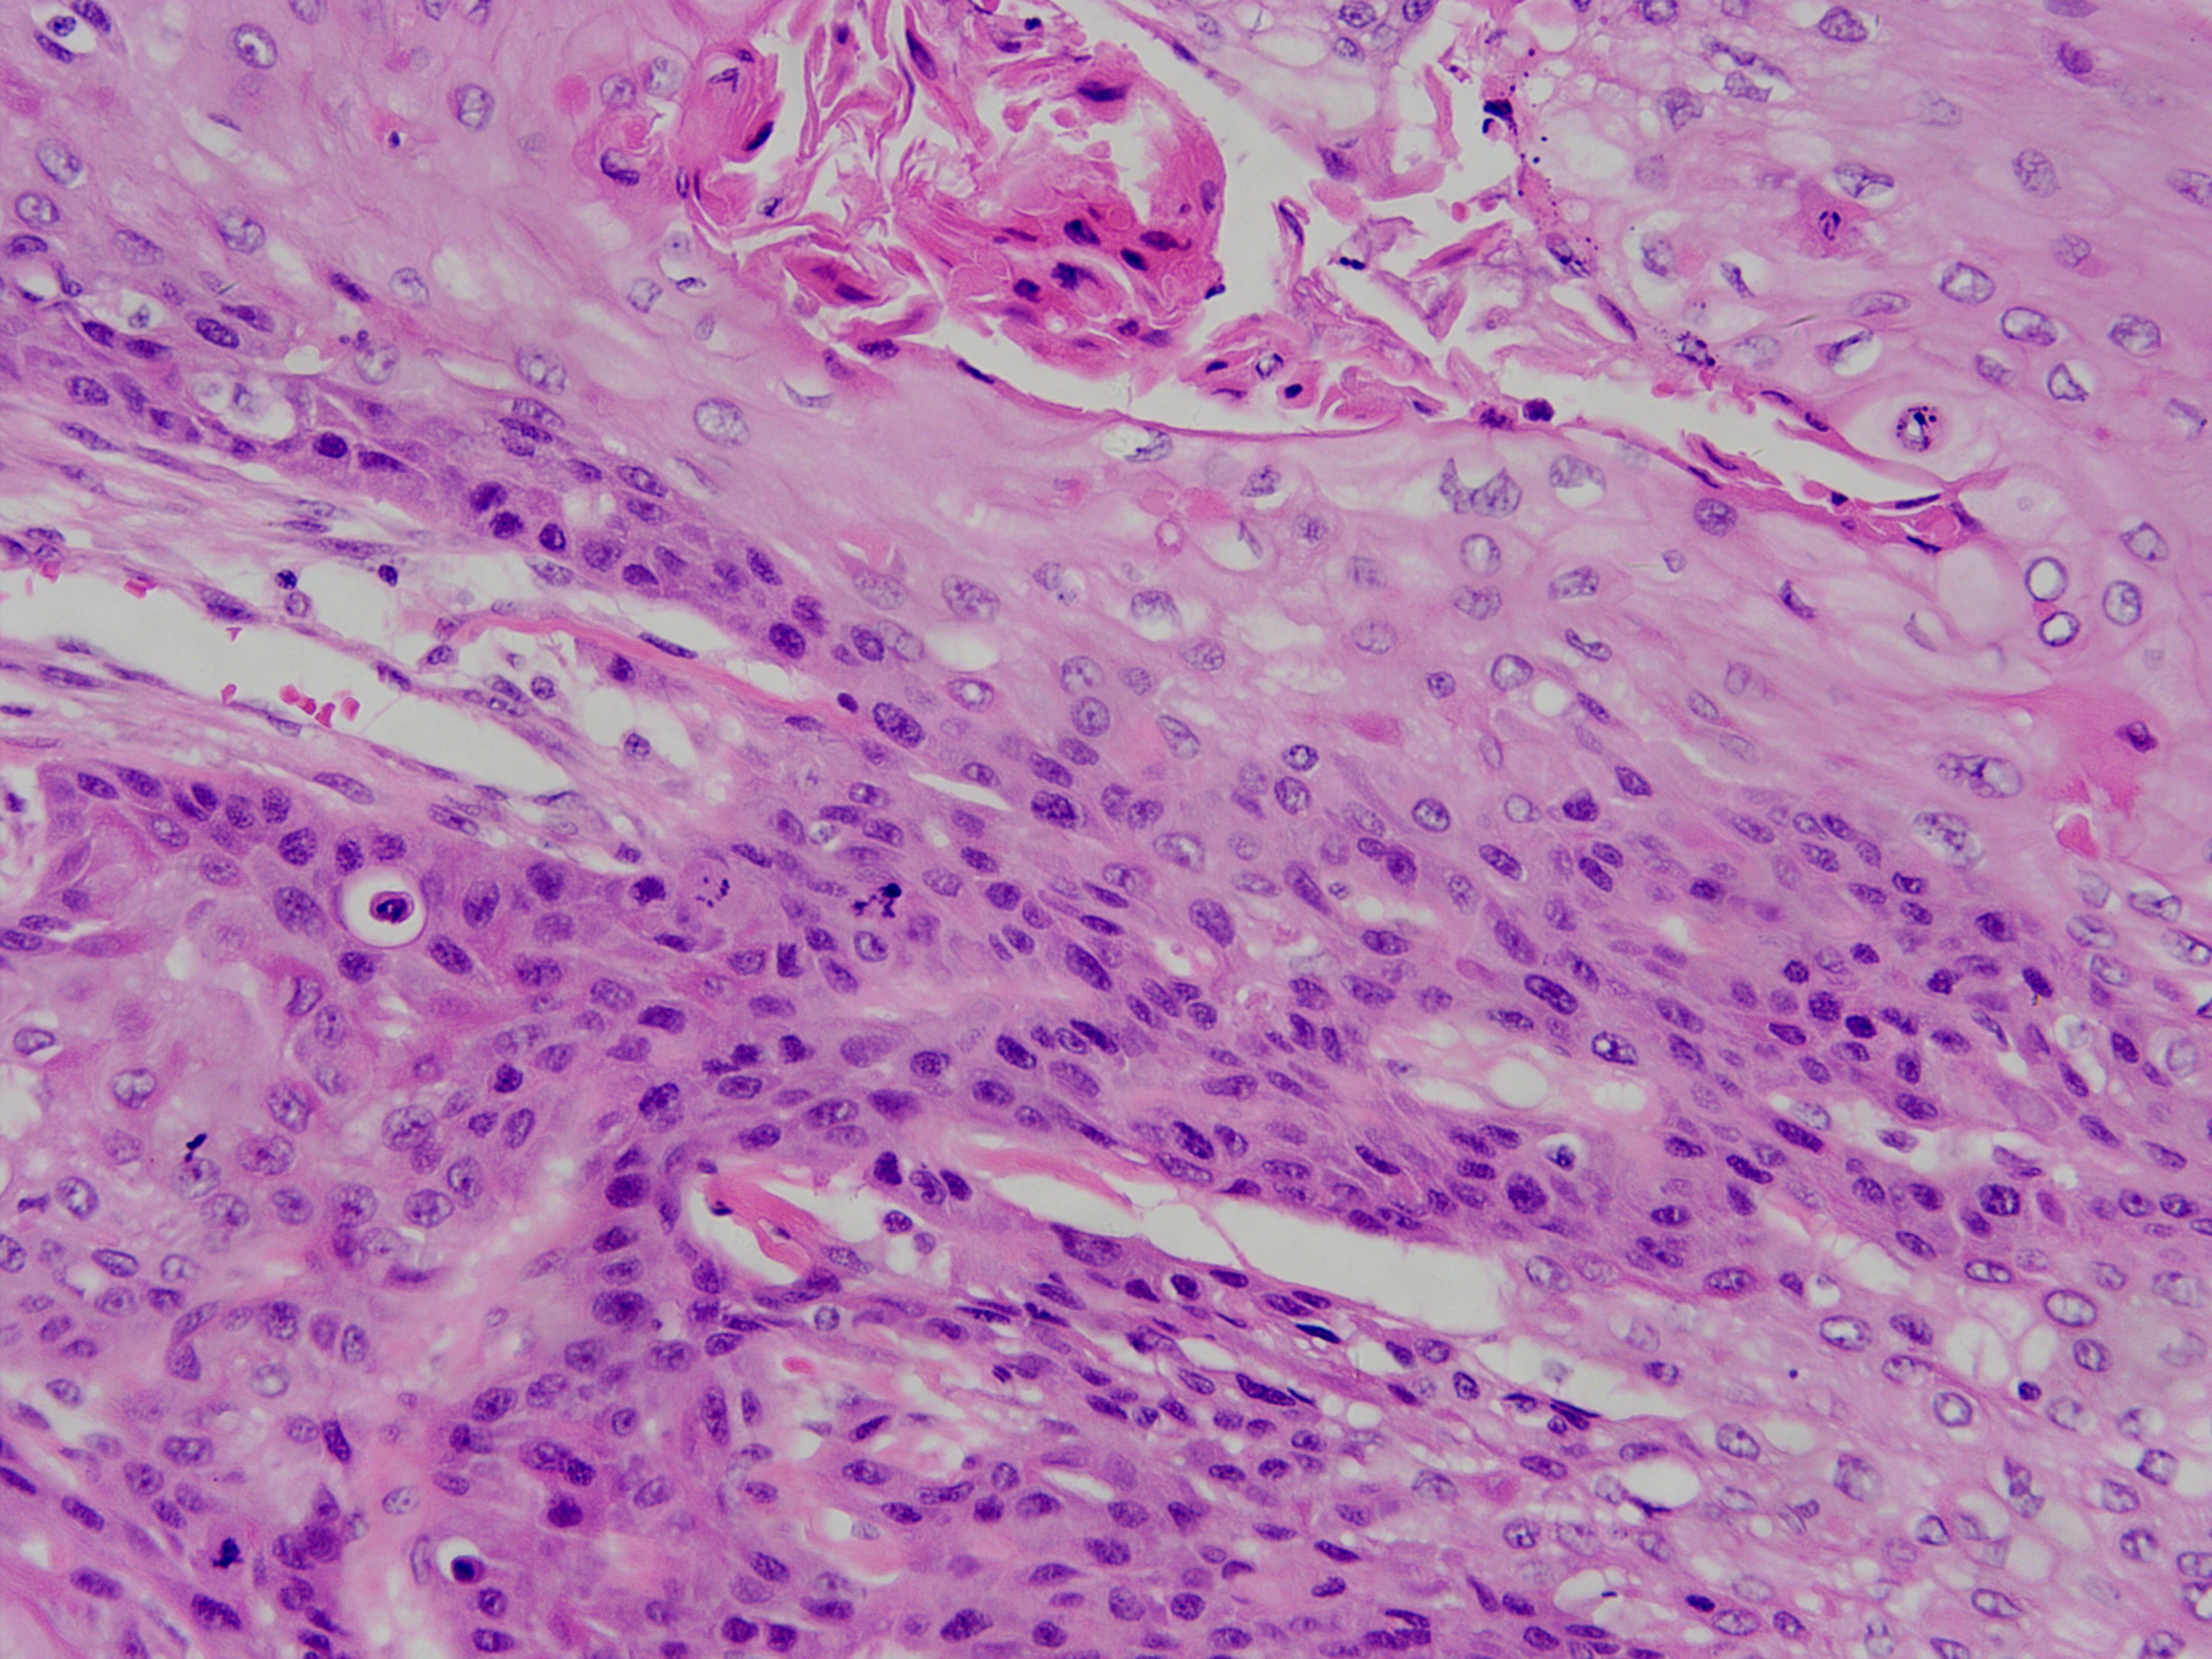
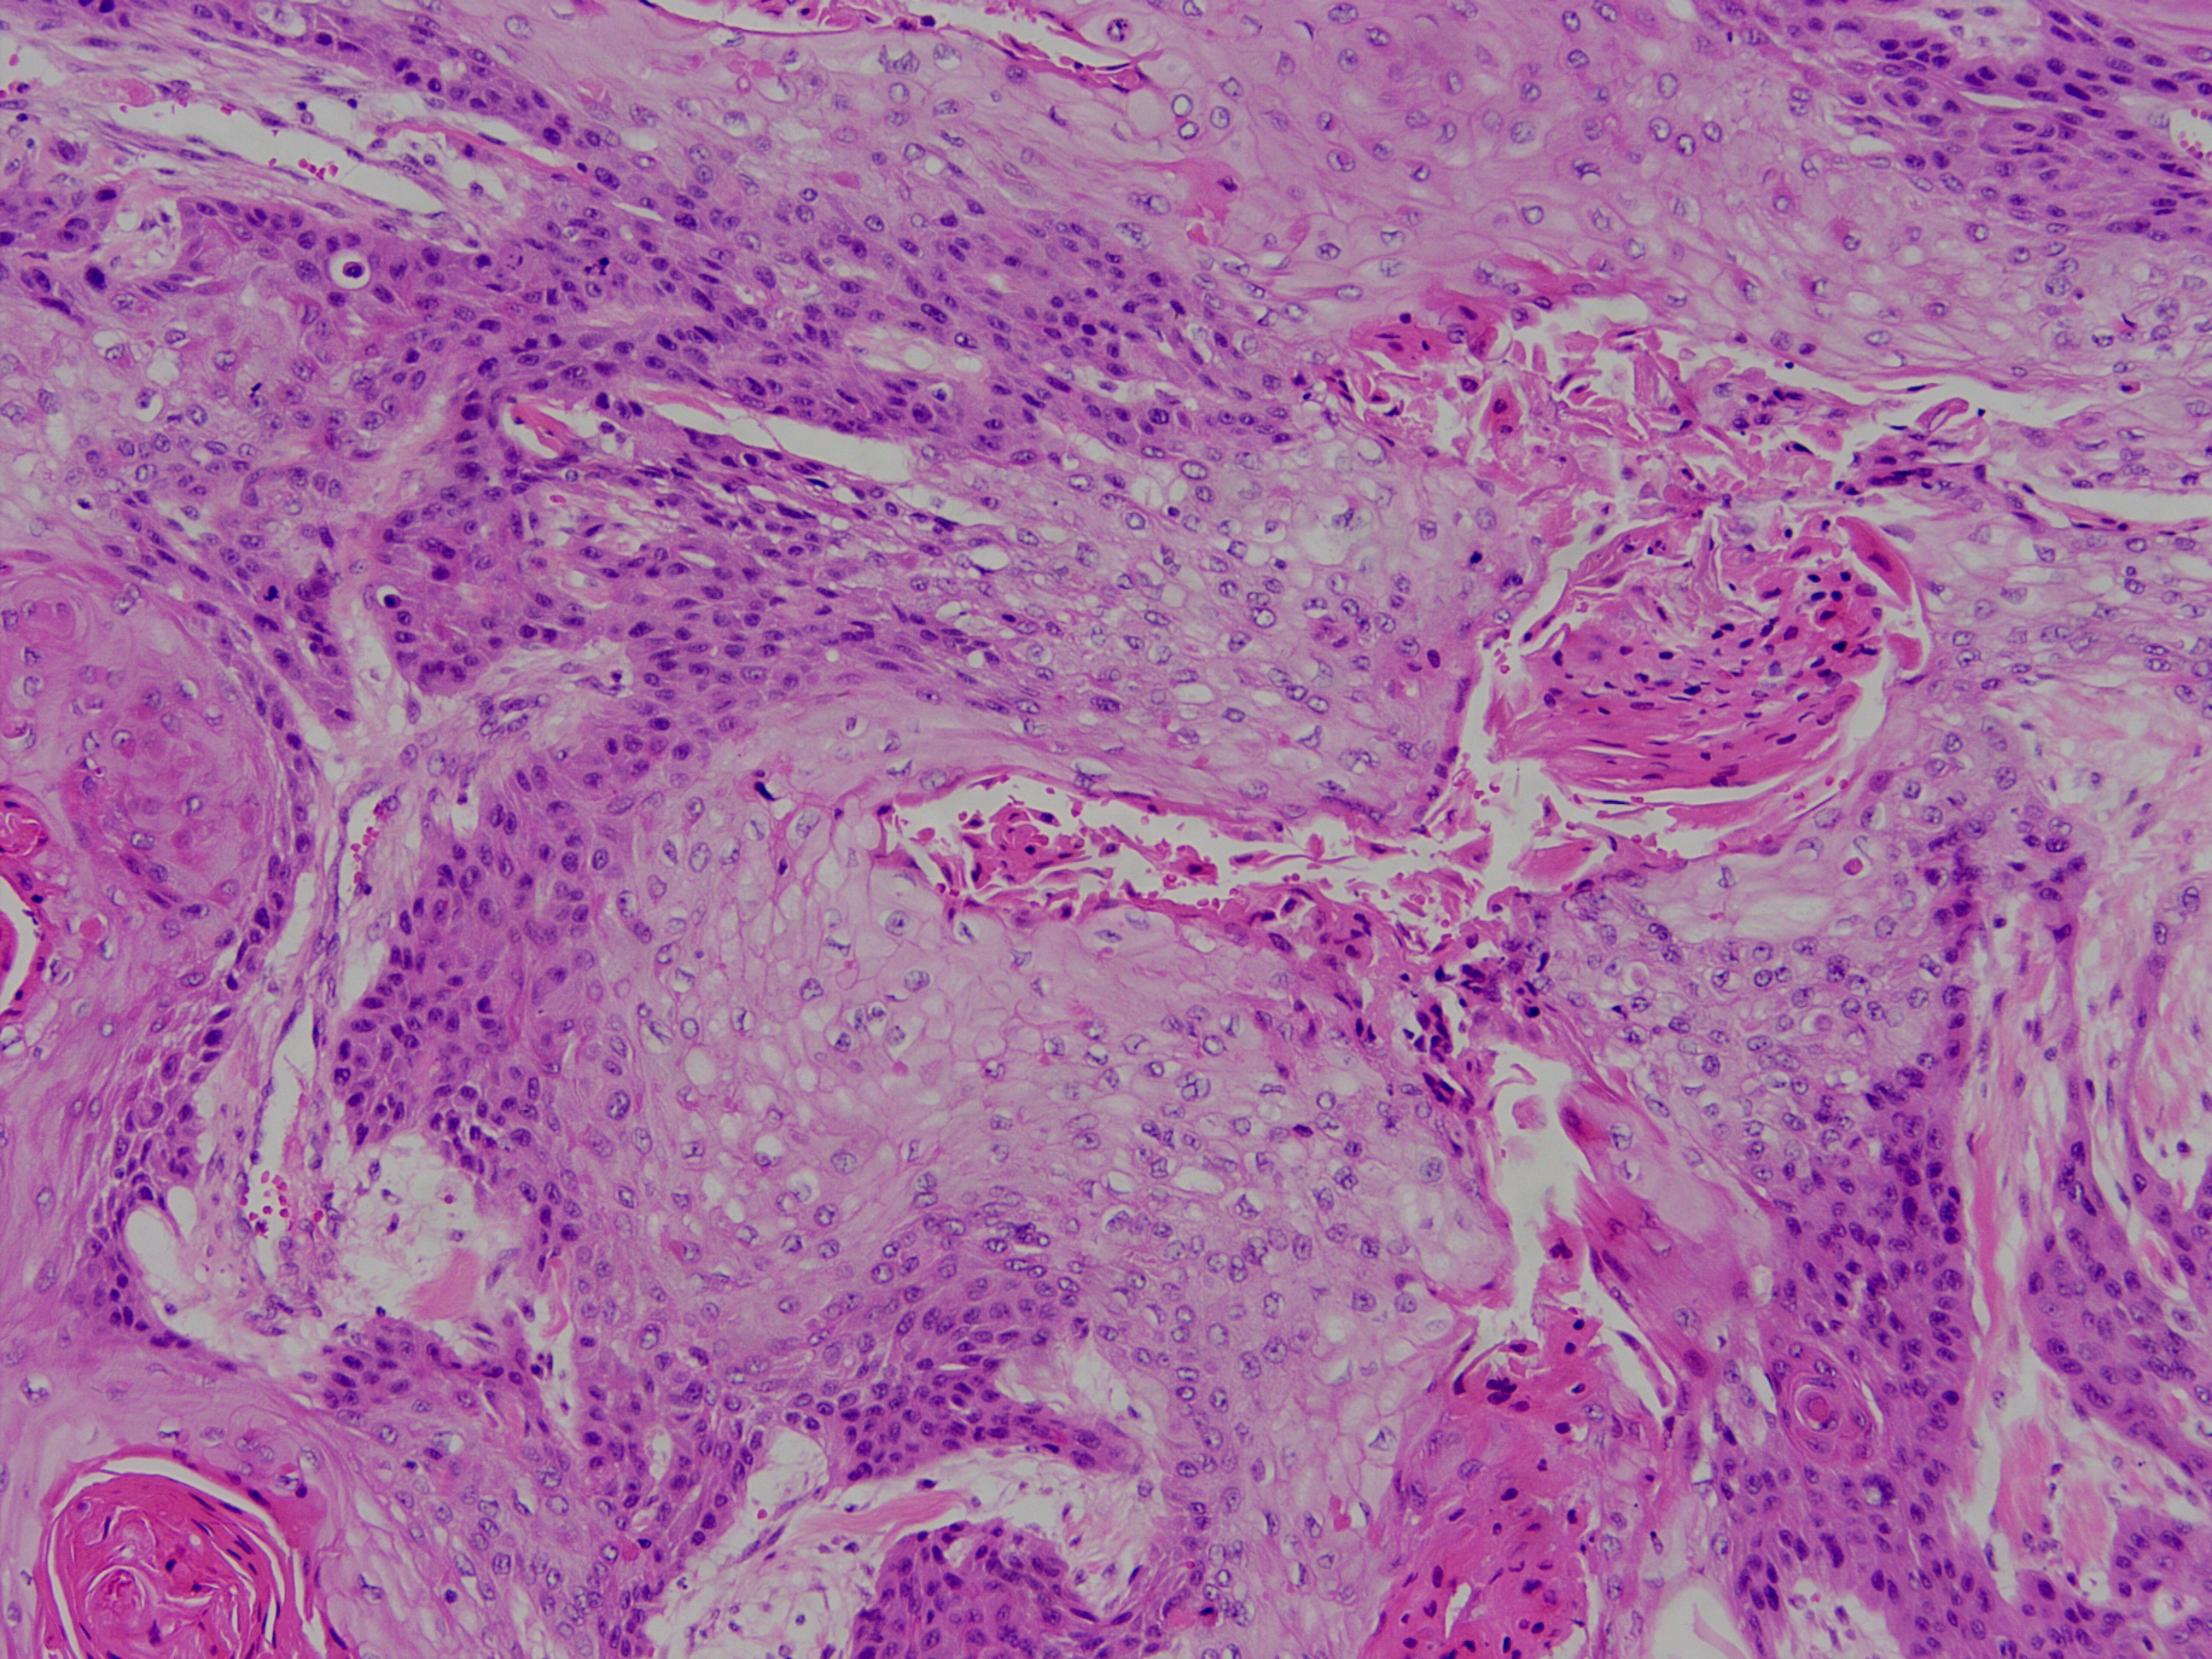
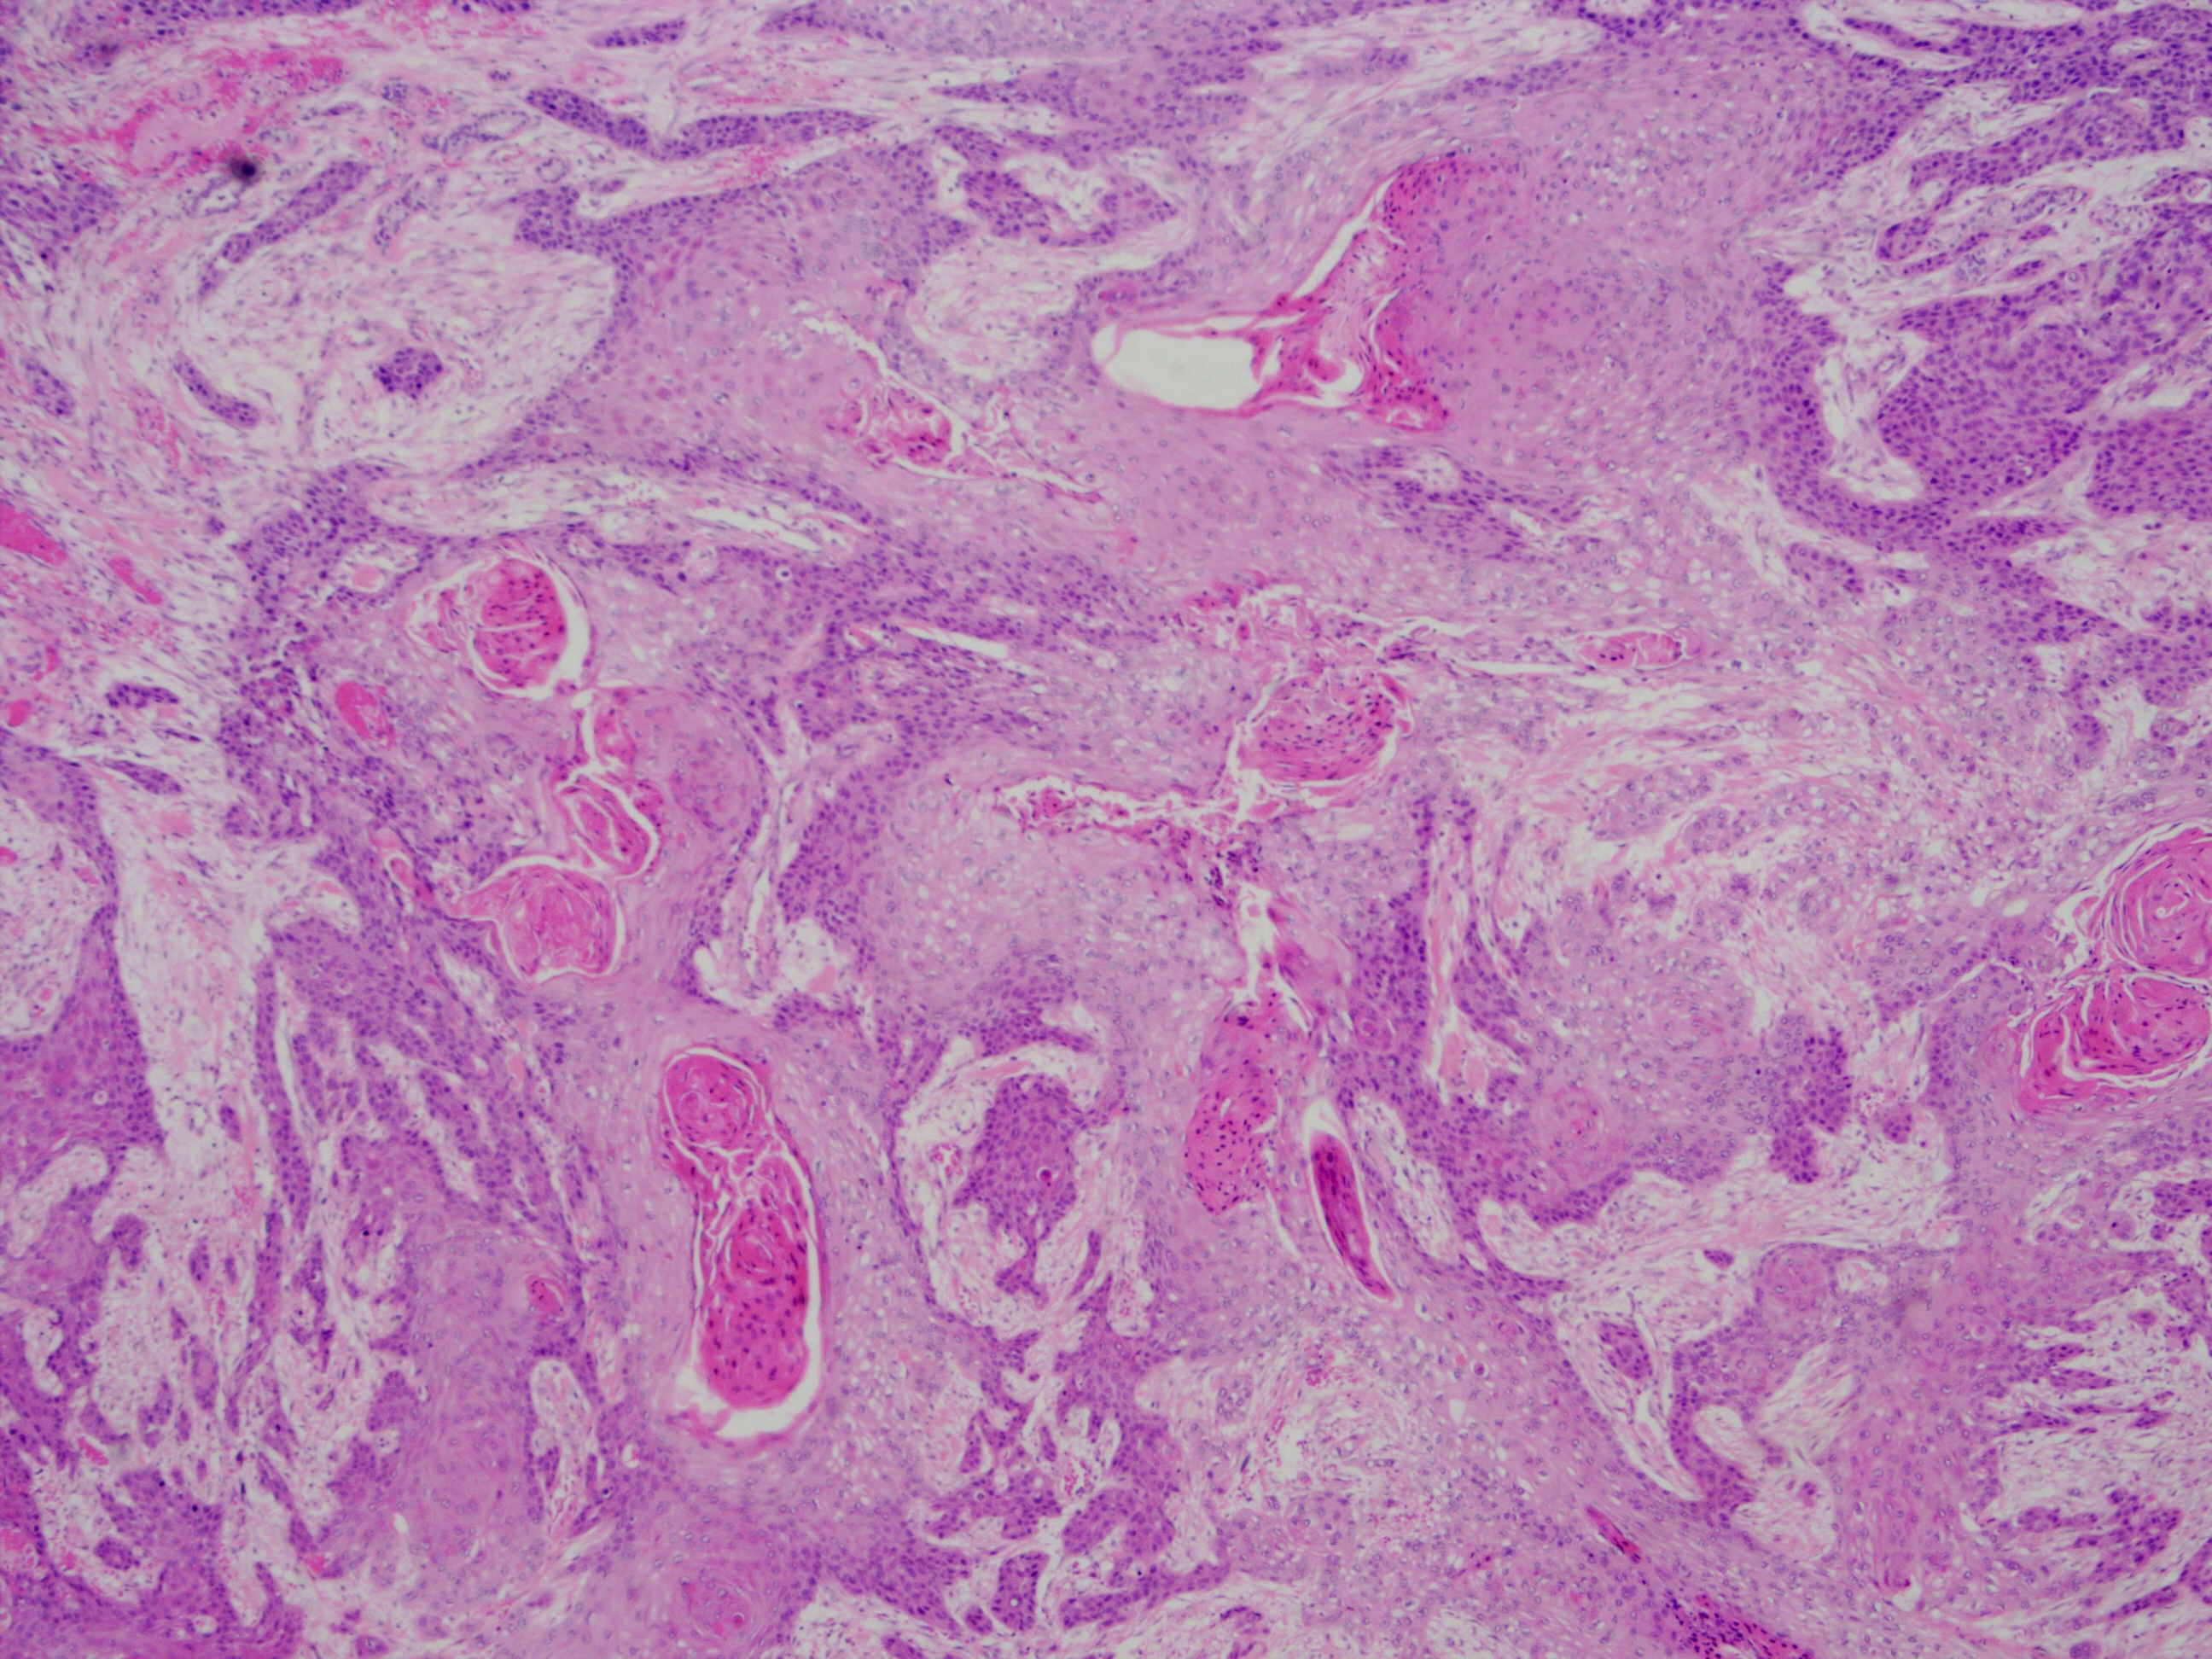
H&E-stained tissue from a patient who had surgery for a lesion of the gingiva or jaw. The photos show the center of the lesion at ×200, ×100 and ×40, in that order.
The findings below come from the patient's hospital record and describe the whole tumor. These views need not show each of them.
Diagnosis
Moderately differentiated oral squamous cell carcinoma.
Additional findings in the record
The record notes perineural invasion (PNI) and lymph node metastasis. The record does not list intravascular tumor emboli. The record gives the surgical margin as negative.